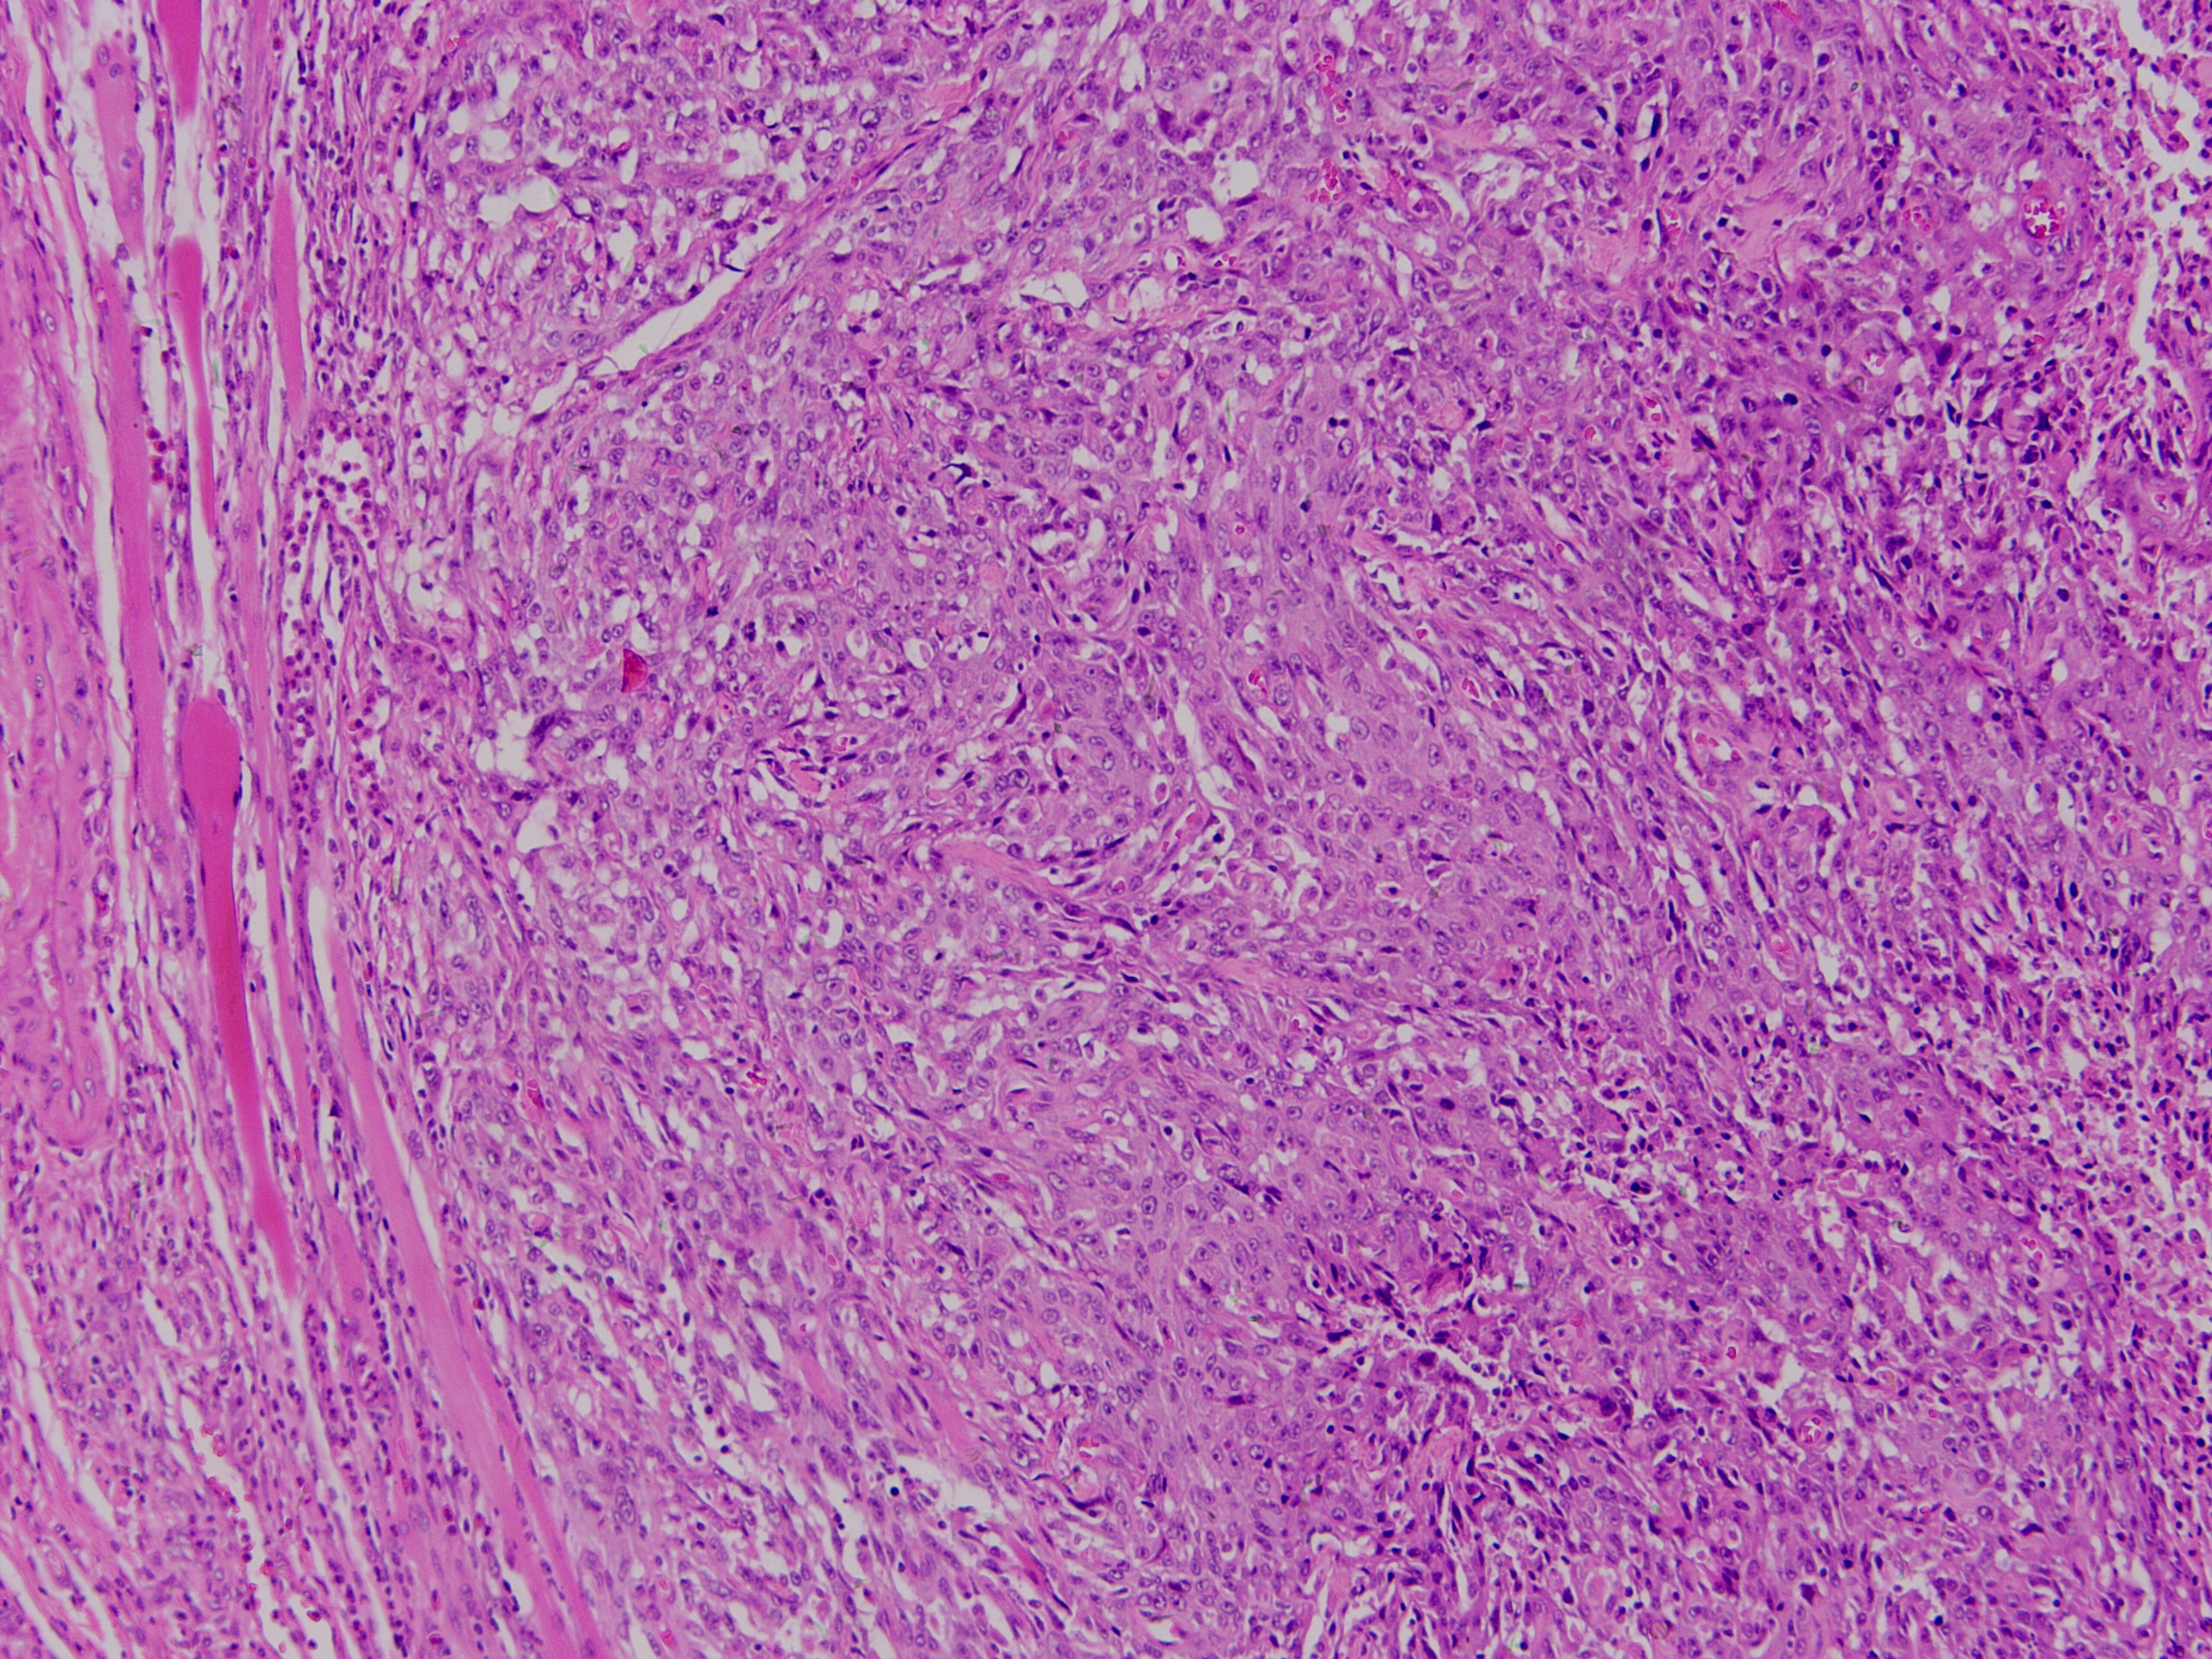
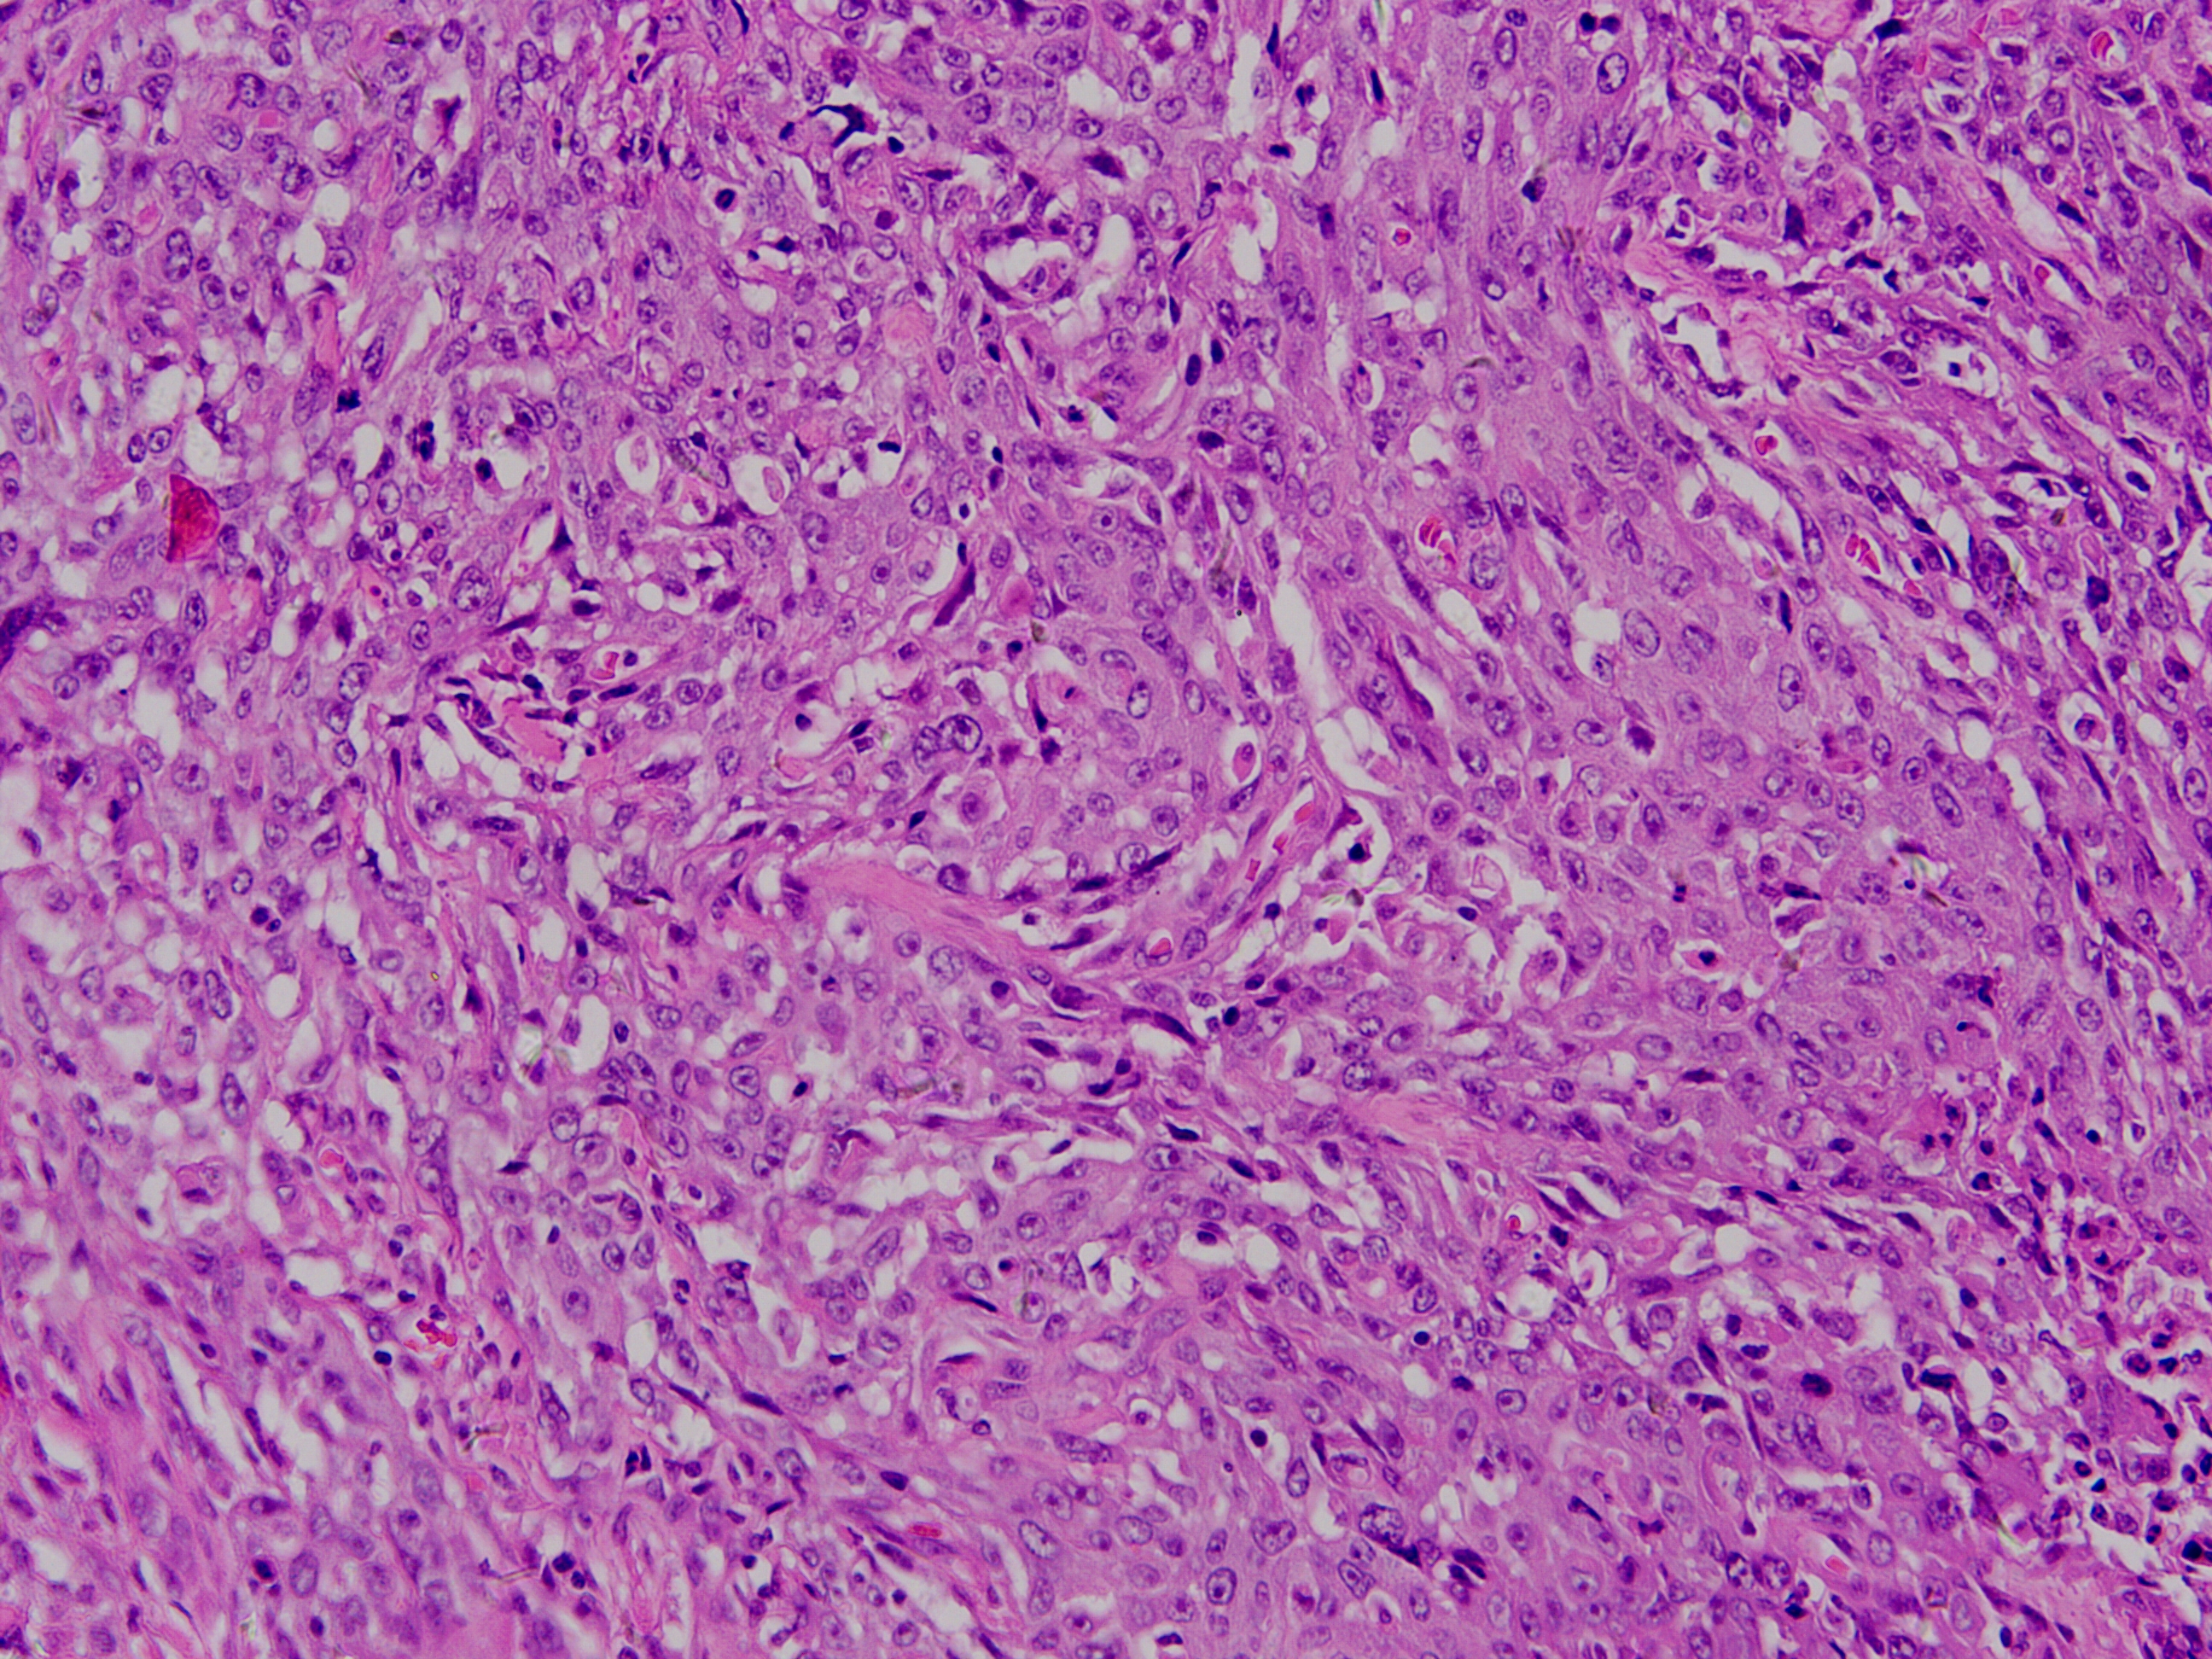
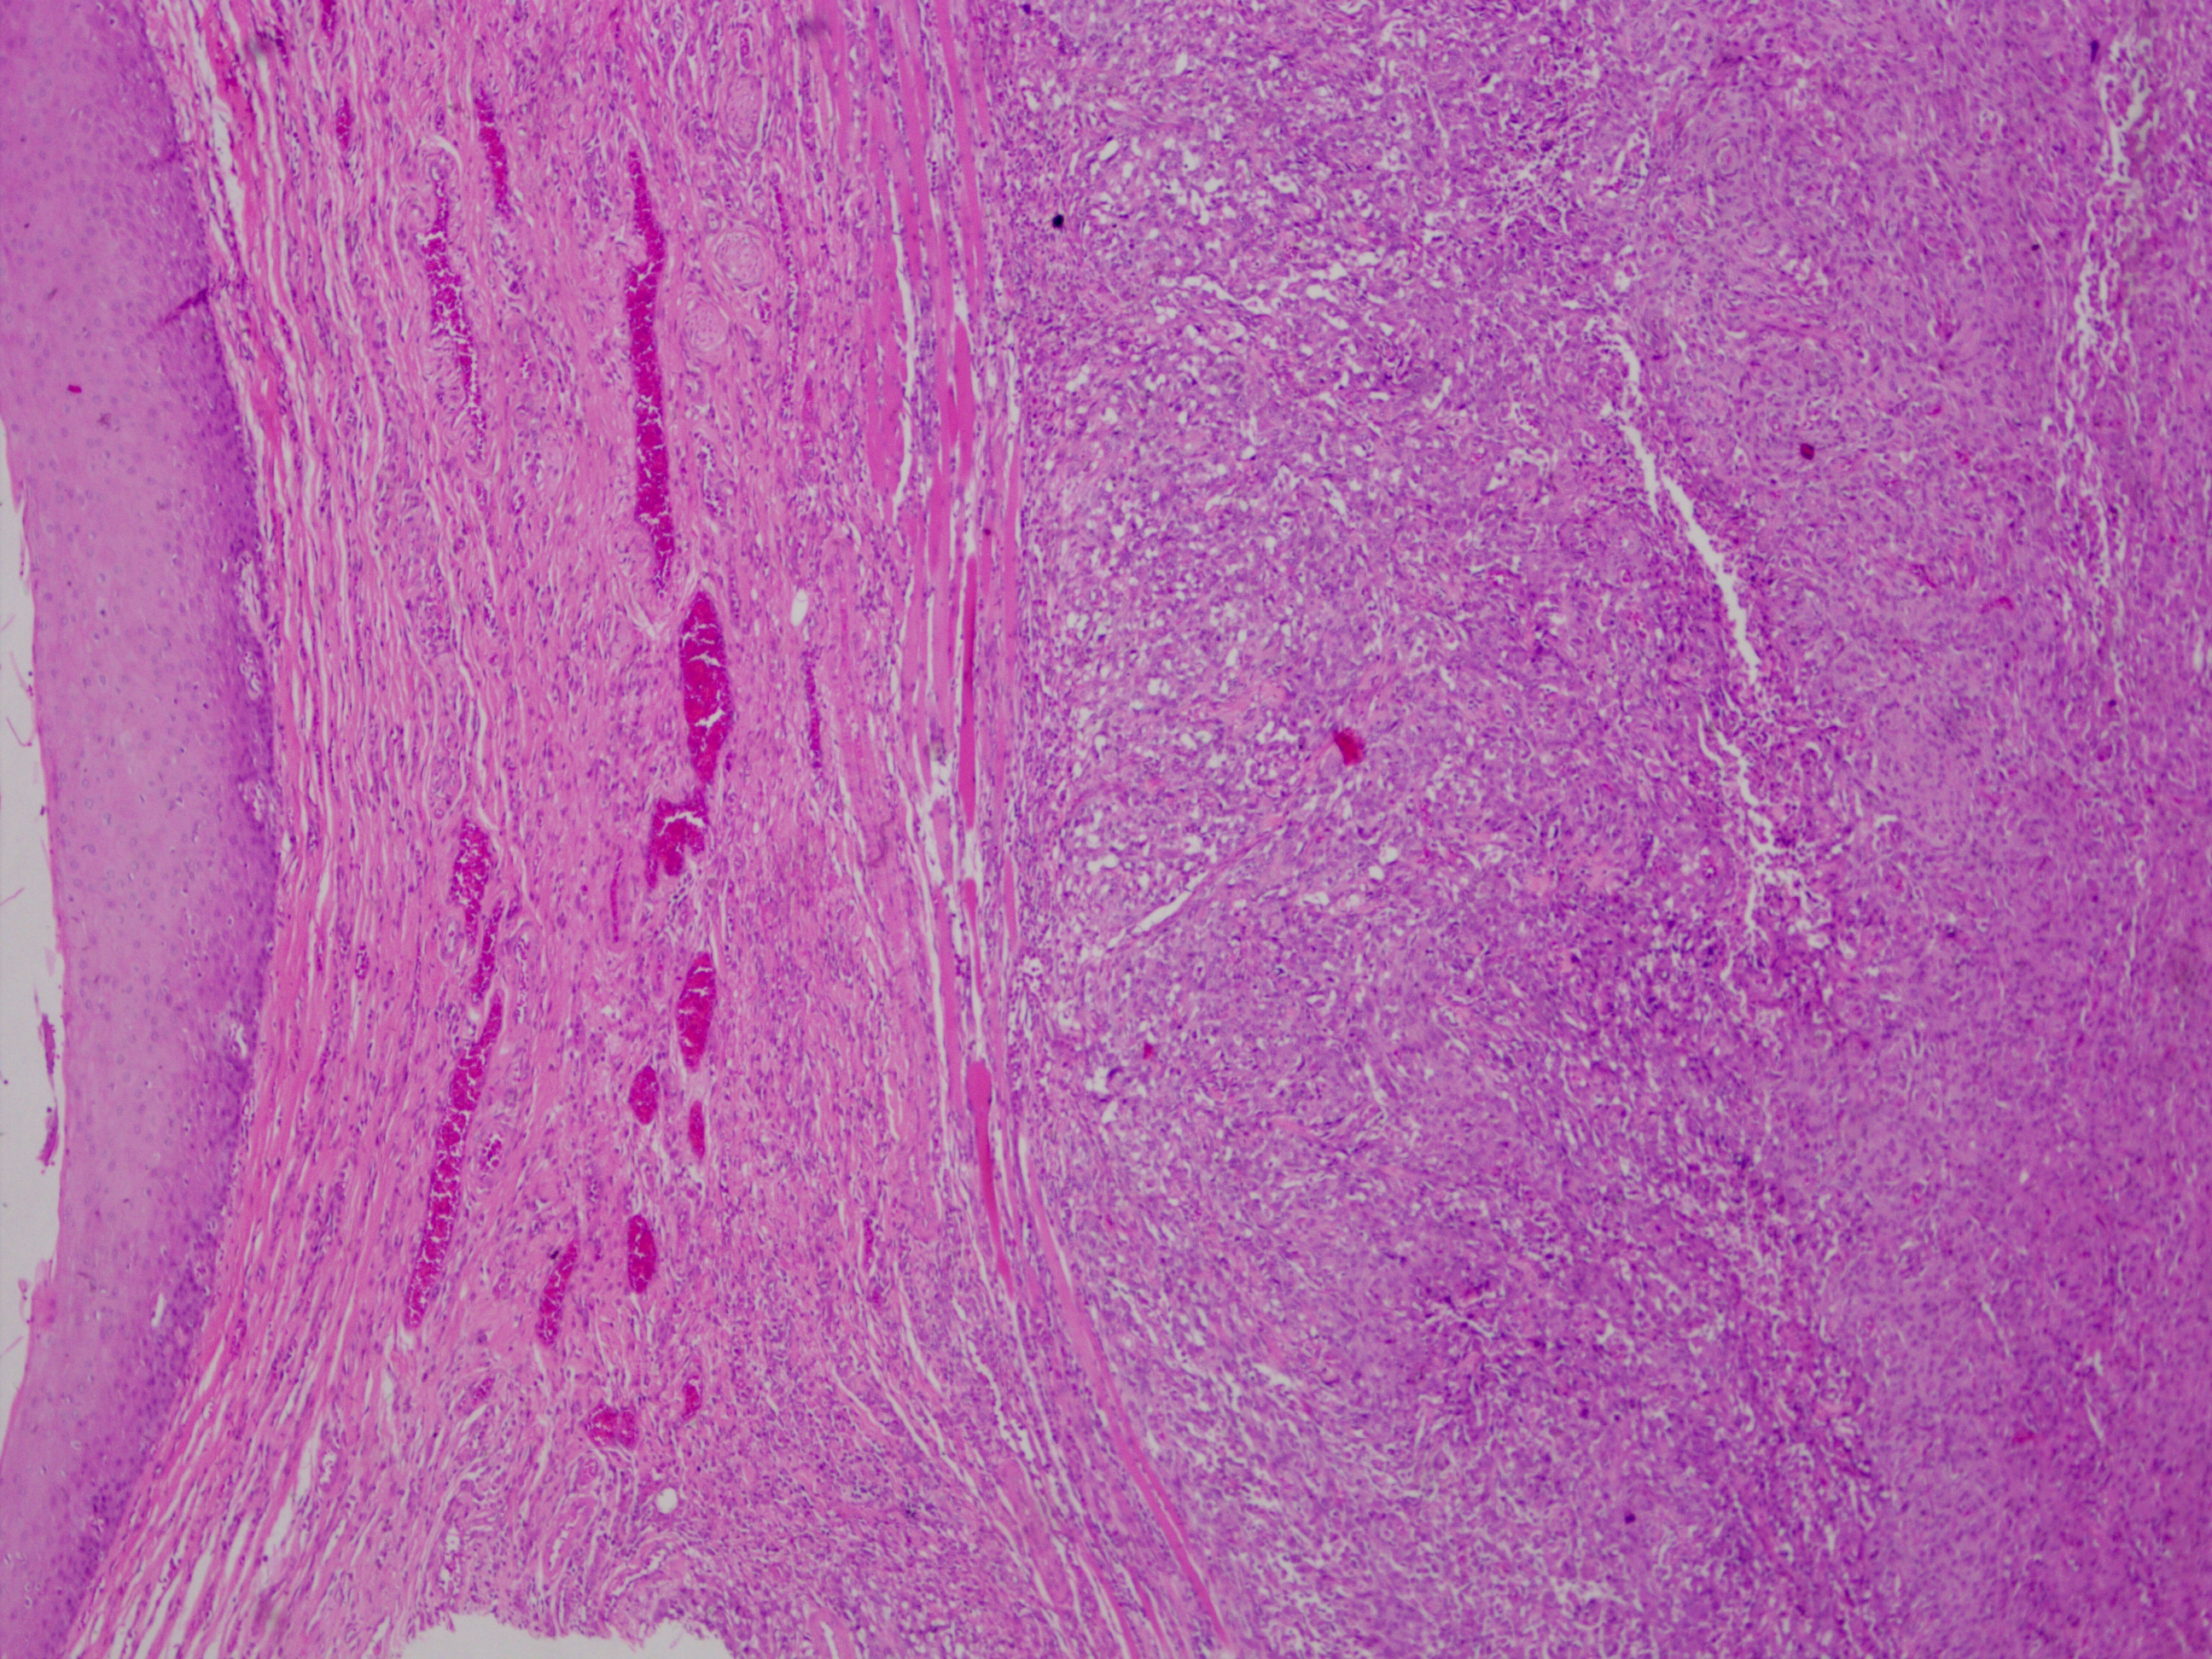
H&E-stained tissue from a patient who had surgery for a lesion of the gingiva or jaw. The photos show the lesion at ×100, ×200 and ×40, in that order.
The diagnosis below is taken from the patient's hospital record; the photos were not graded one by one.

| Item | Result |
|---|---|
| Diagnosis | squamous cell carcinoma |
| Tumor differentiation | poorly differentiated |